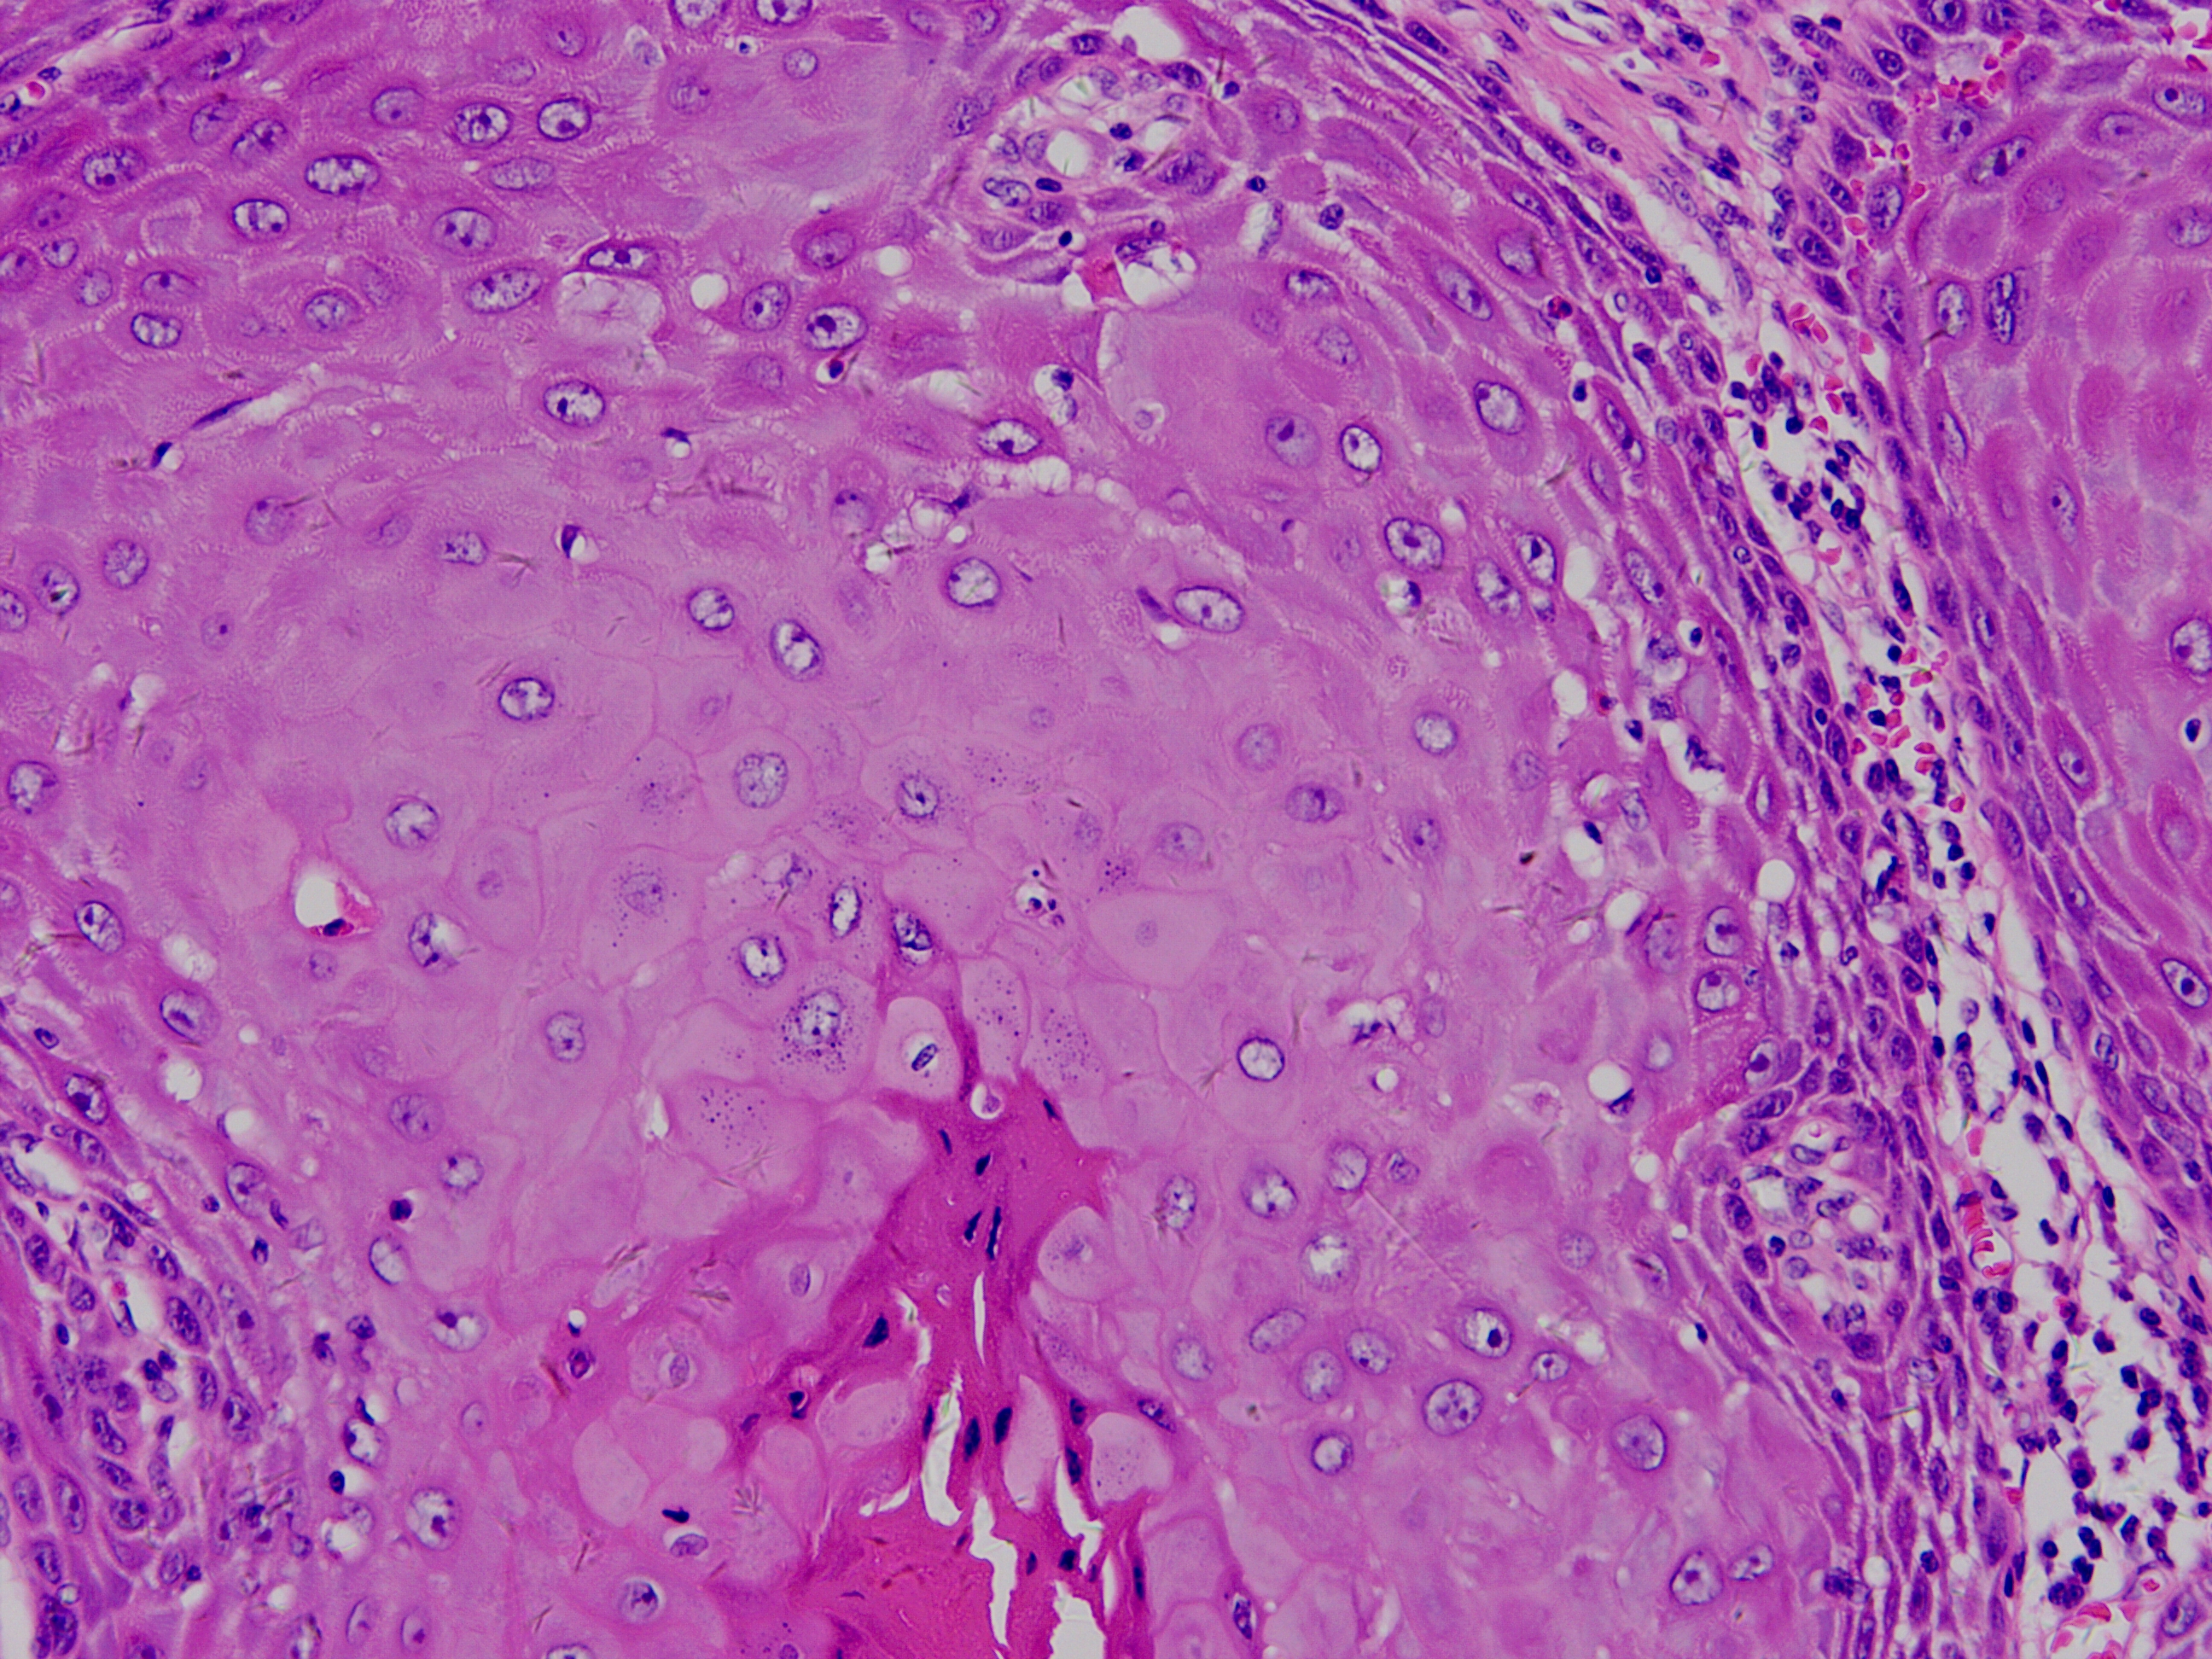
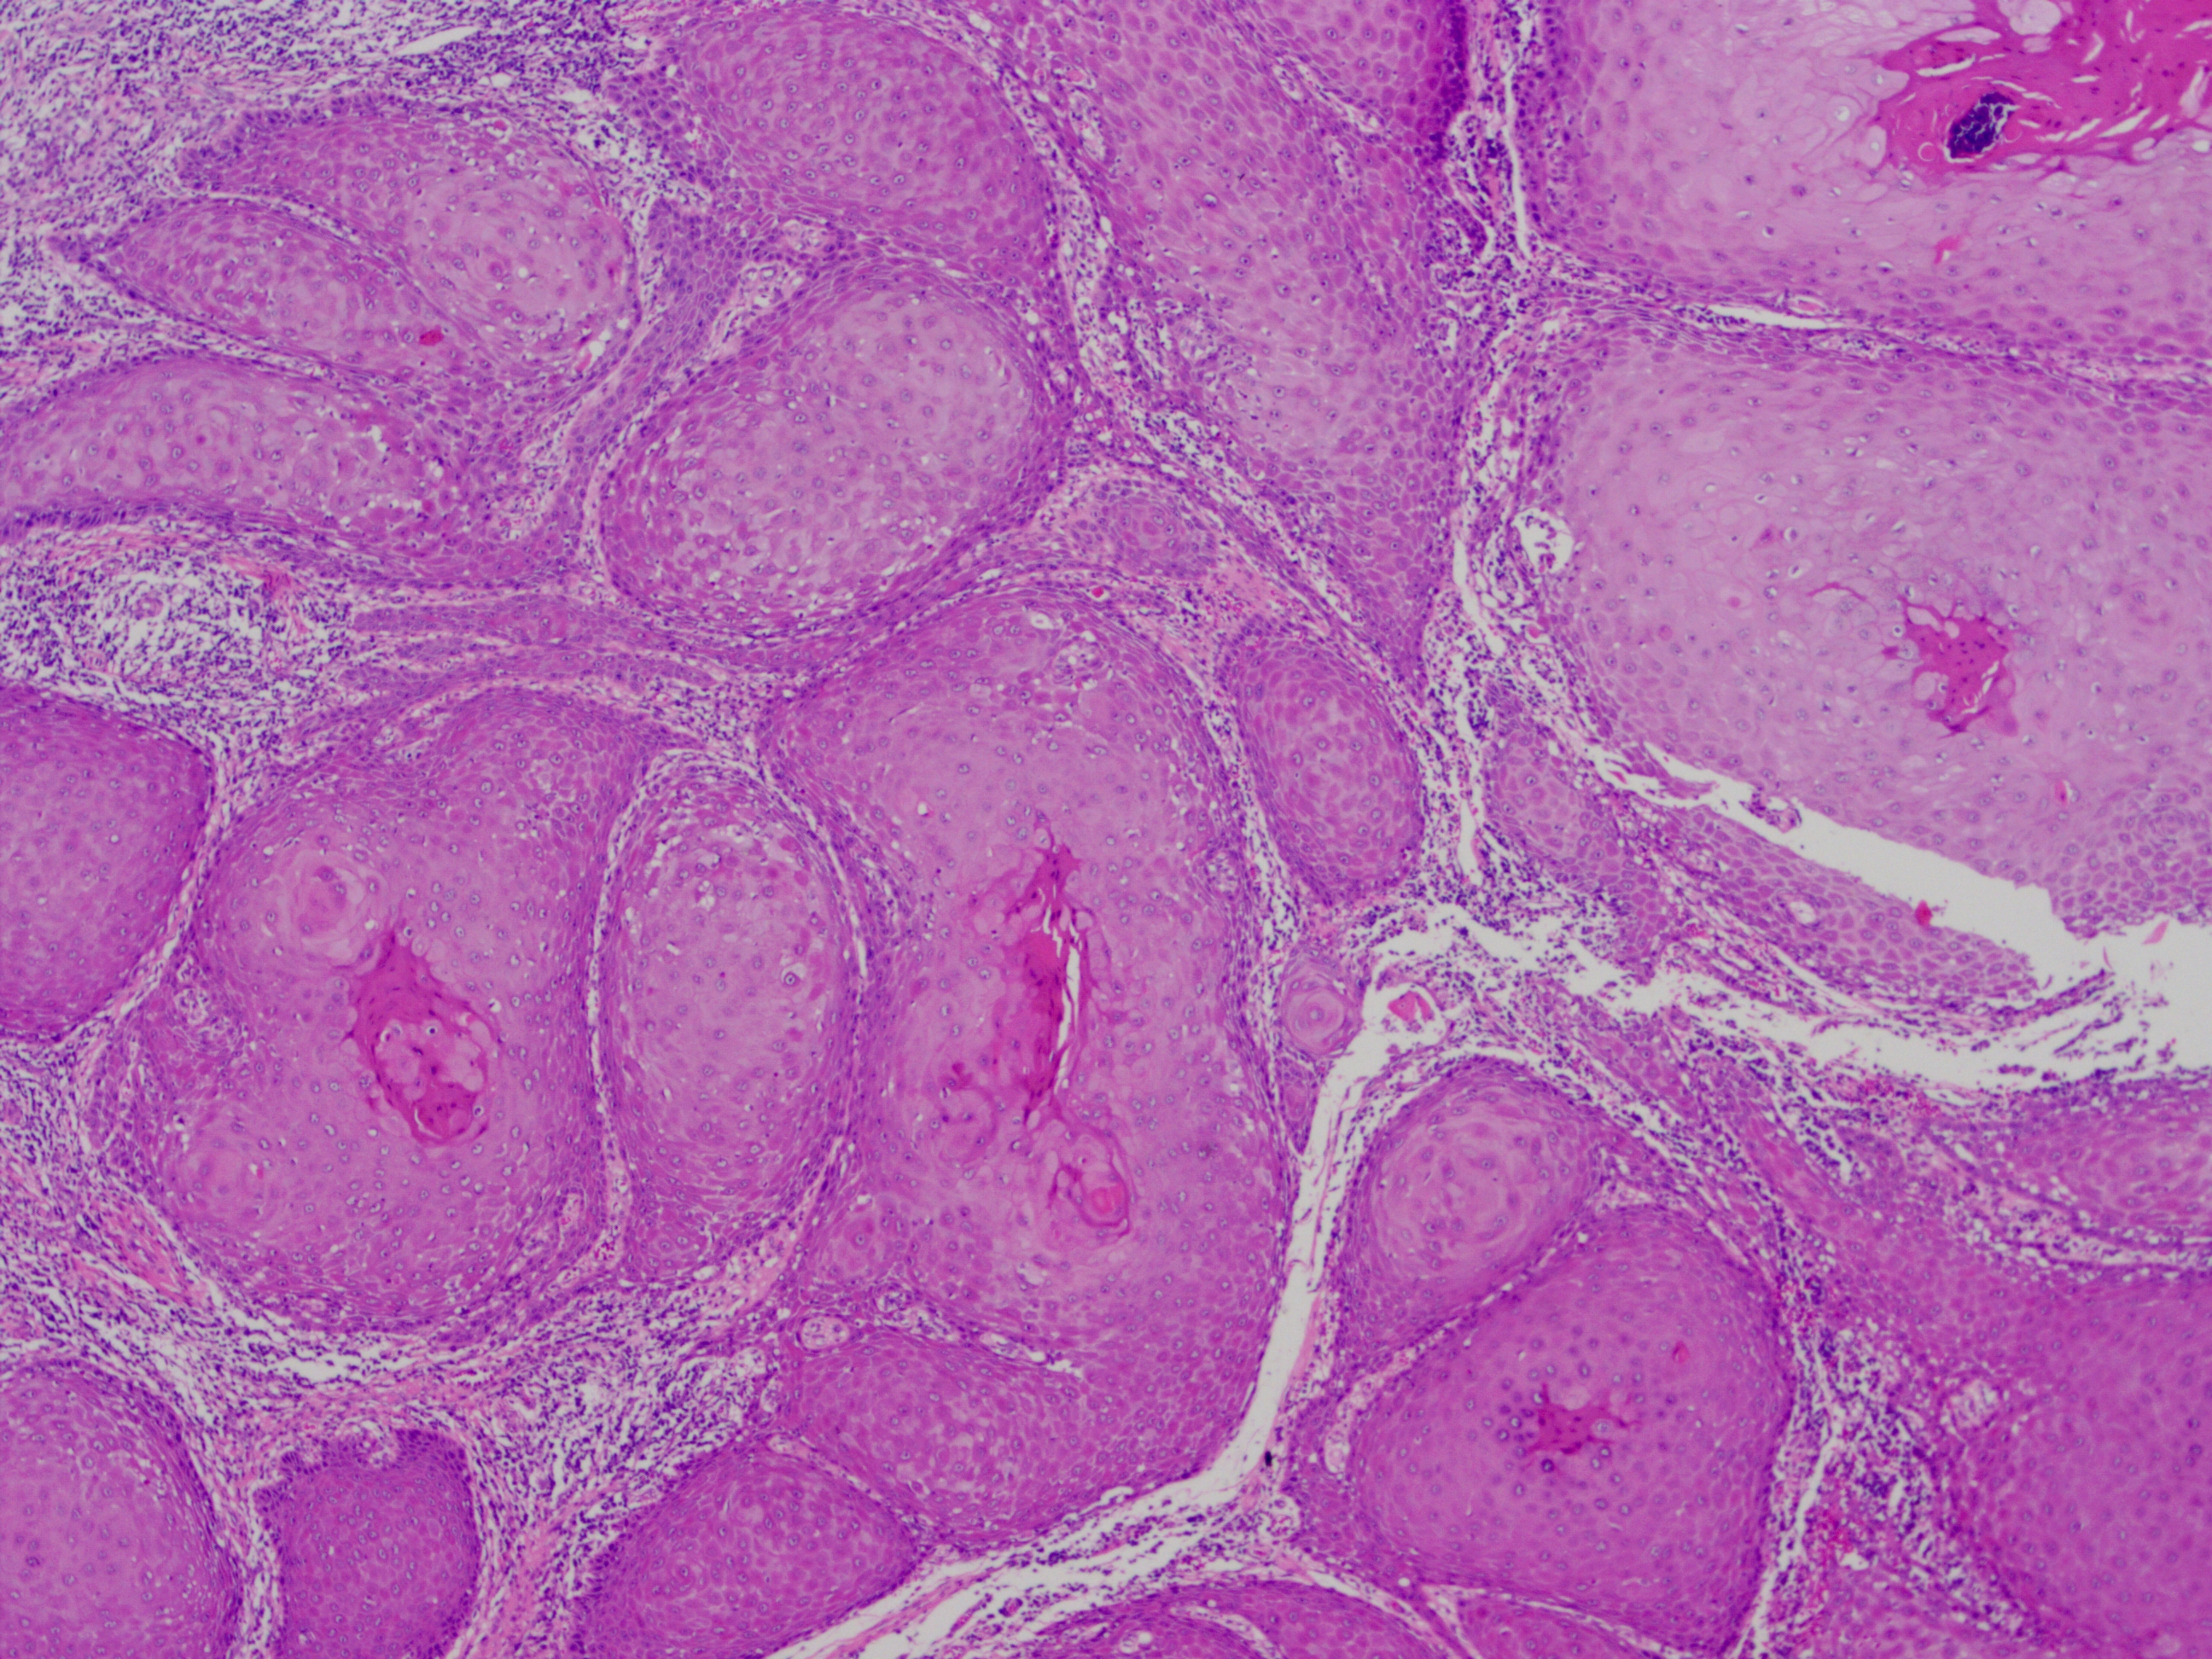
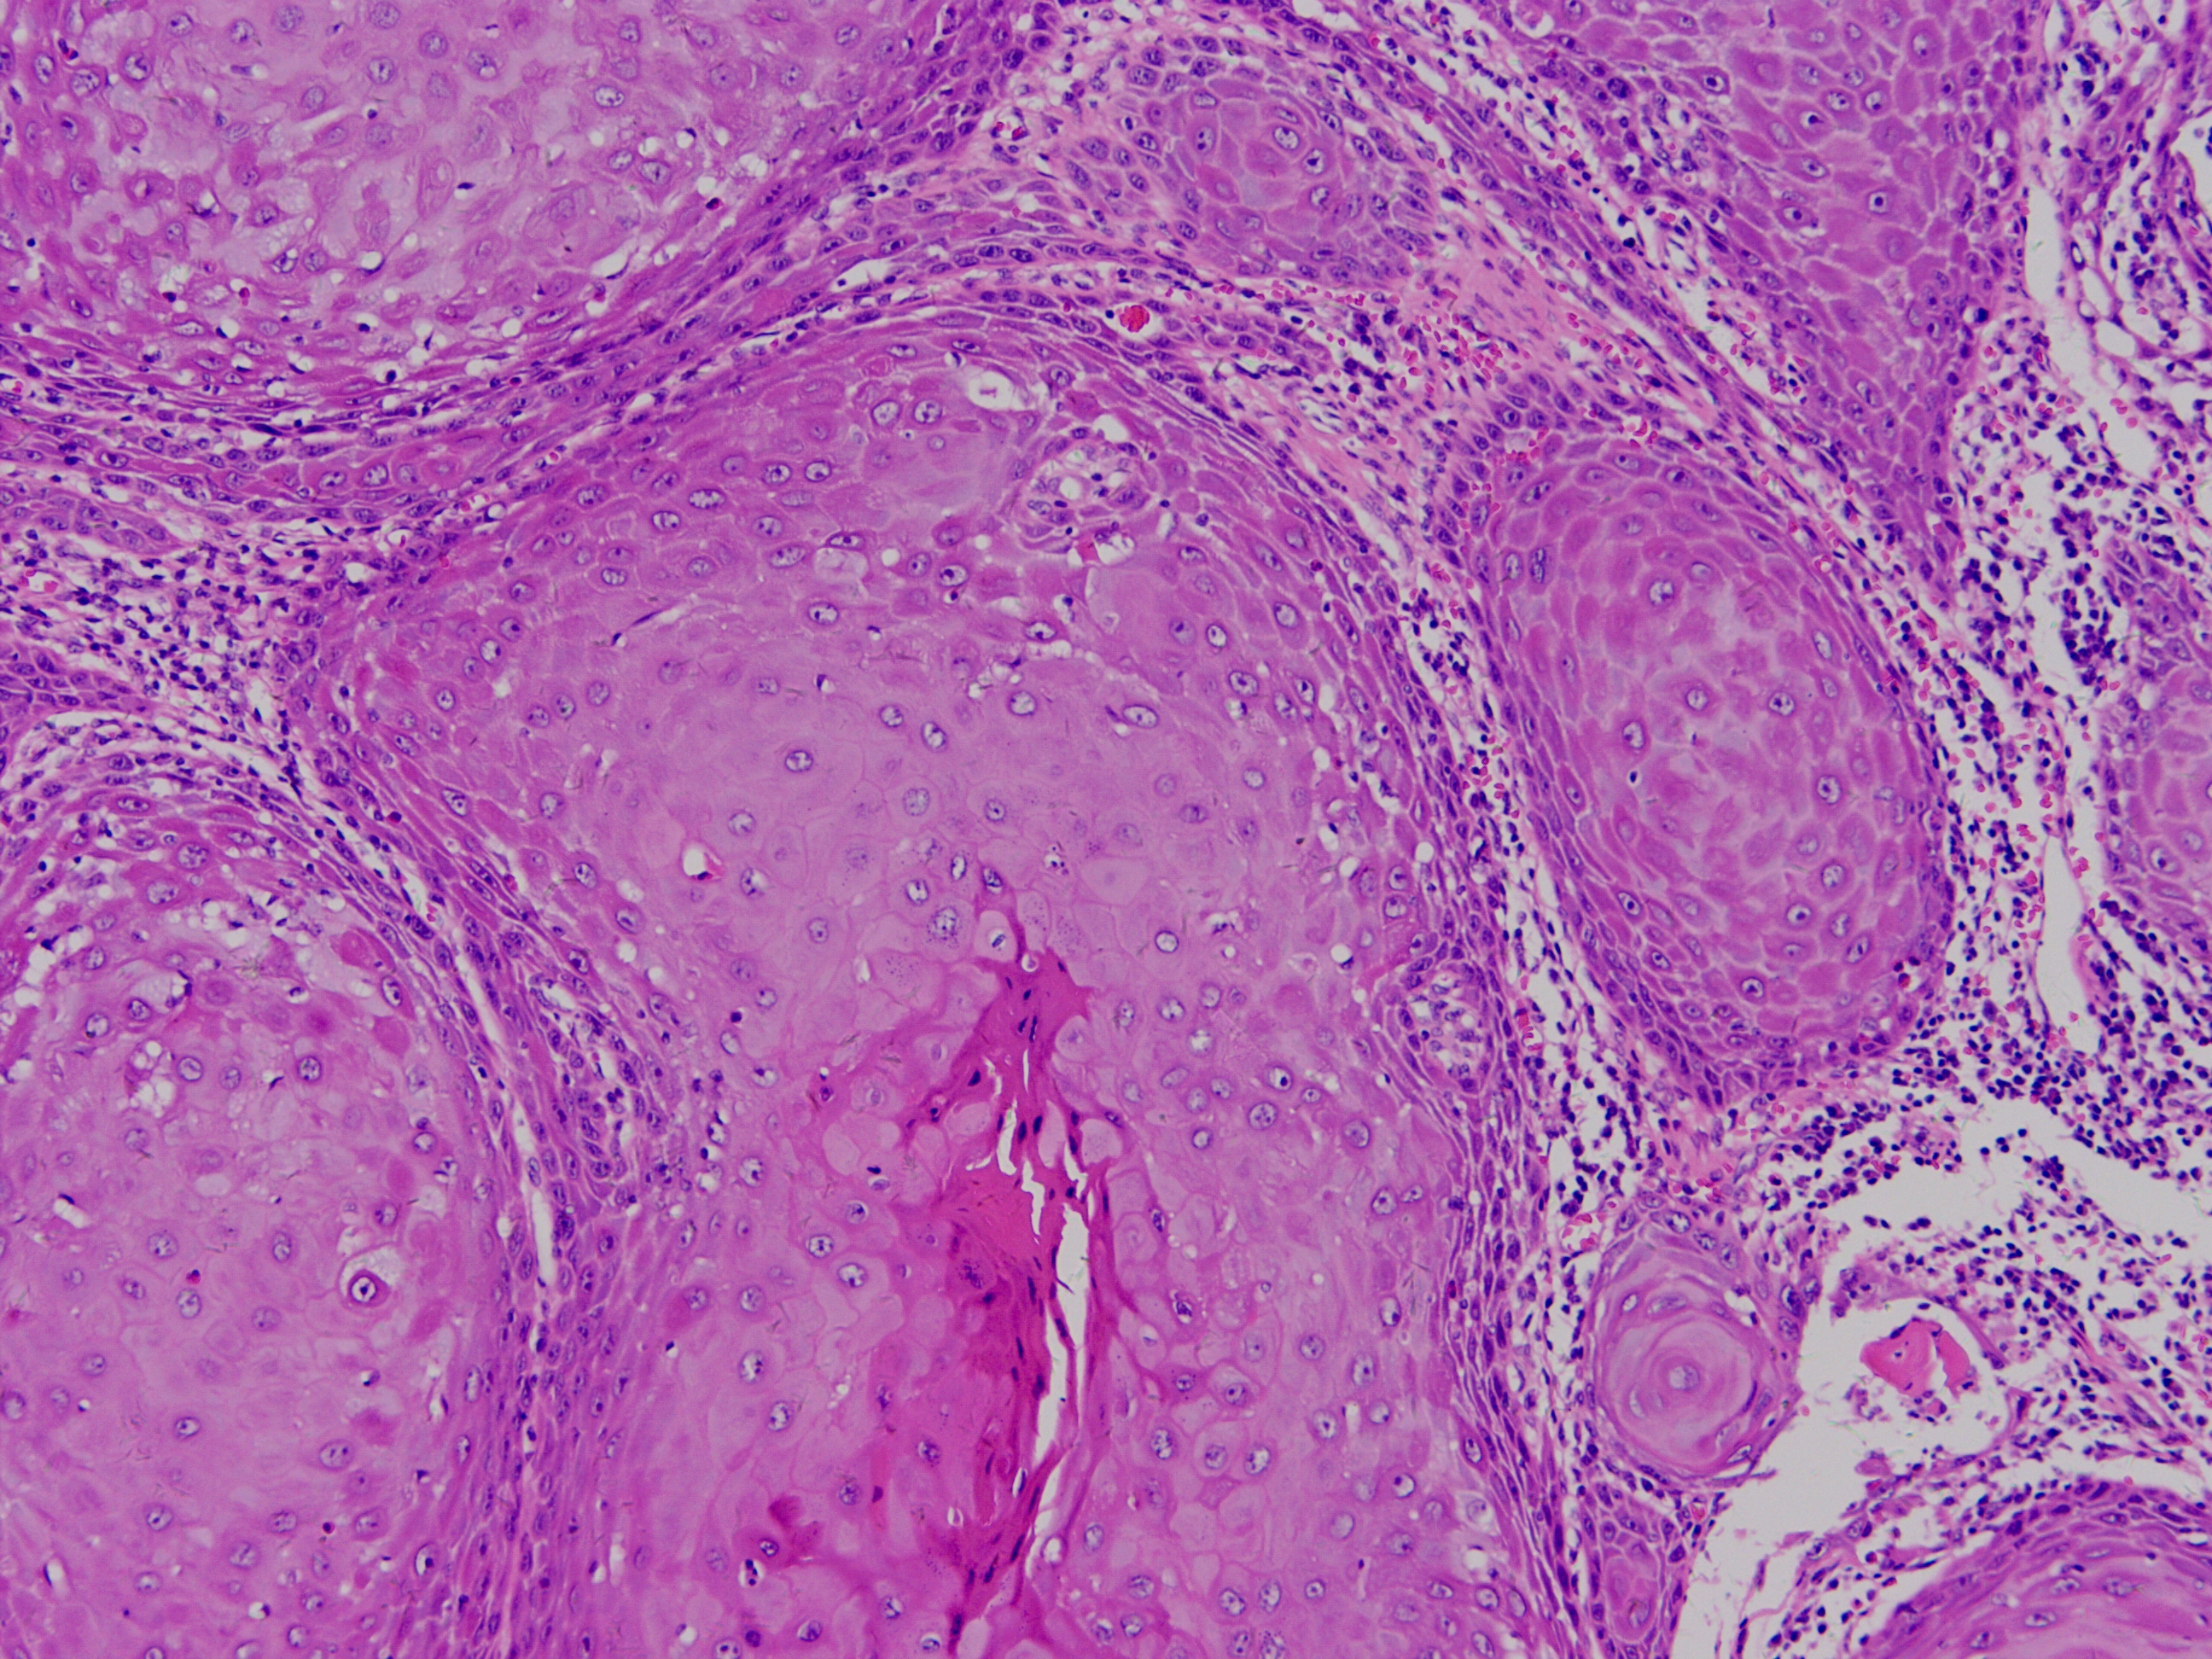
H&E section from the gingiva or jaw showing the central part of the tumor at total magnifications of 200×, 40× and 100×, in that order.
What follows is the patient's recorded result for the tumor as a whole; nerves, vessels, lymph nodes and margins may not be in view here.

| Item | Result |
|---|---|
| Diagnosis | squamous cell carcinoma |
| Tumor differentiation | well differentiated |
| Perineural invasion | not noted |
| Vascular invasion | not noted |
| Surgical margin | clear of tumor |